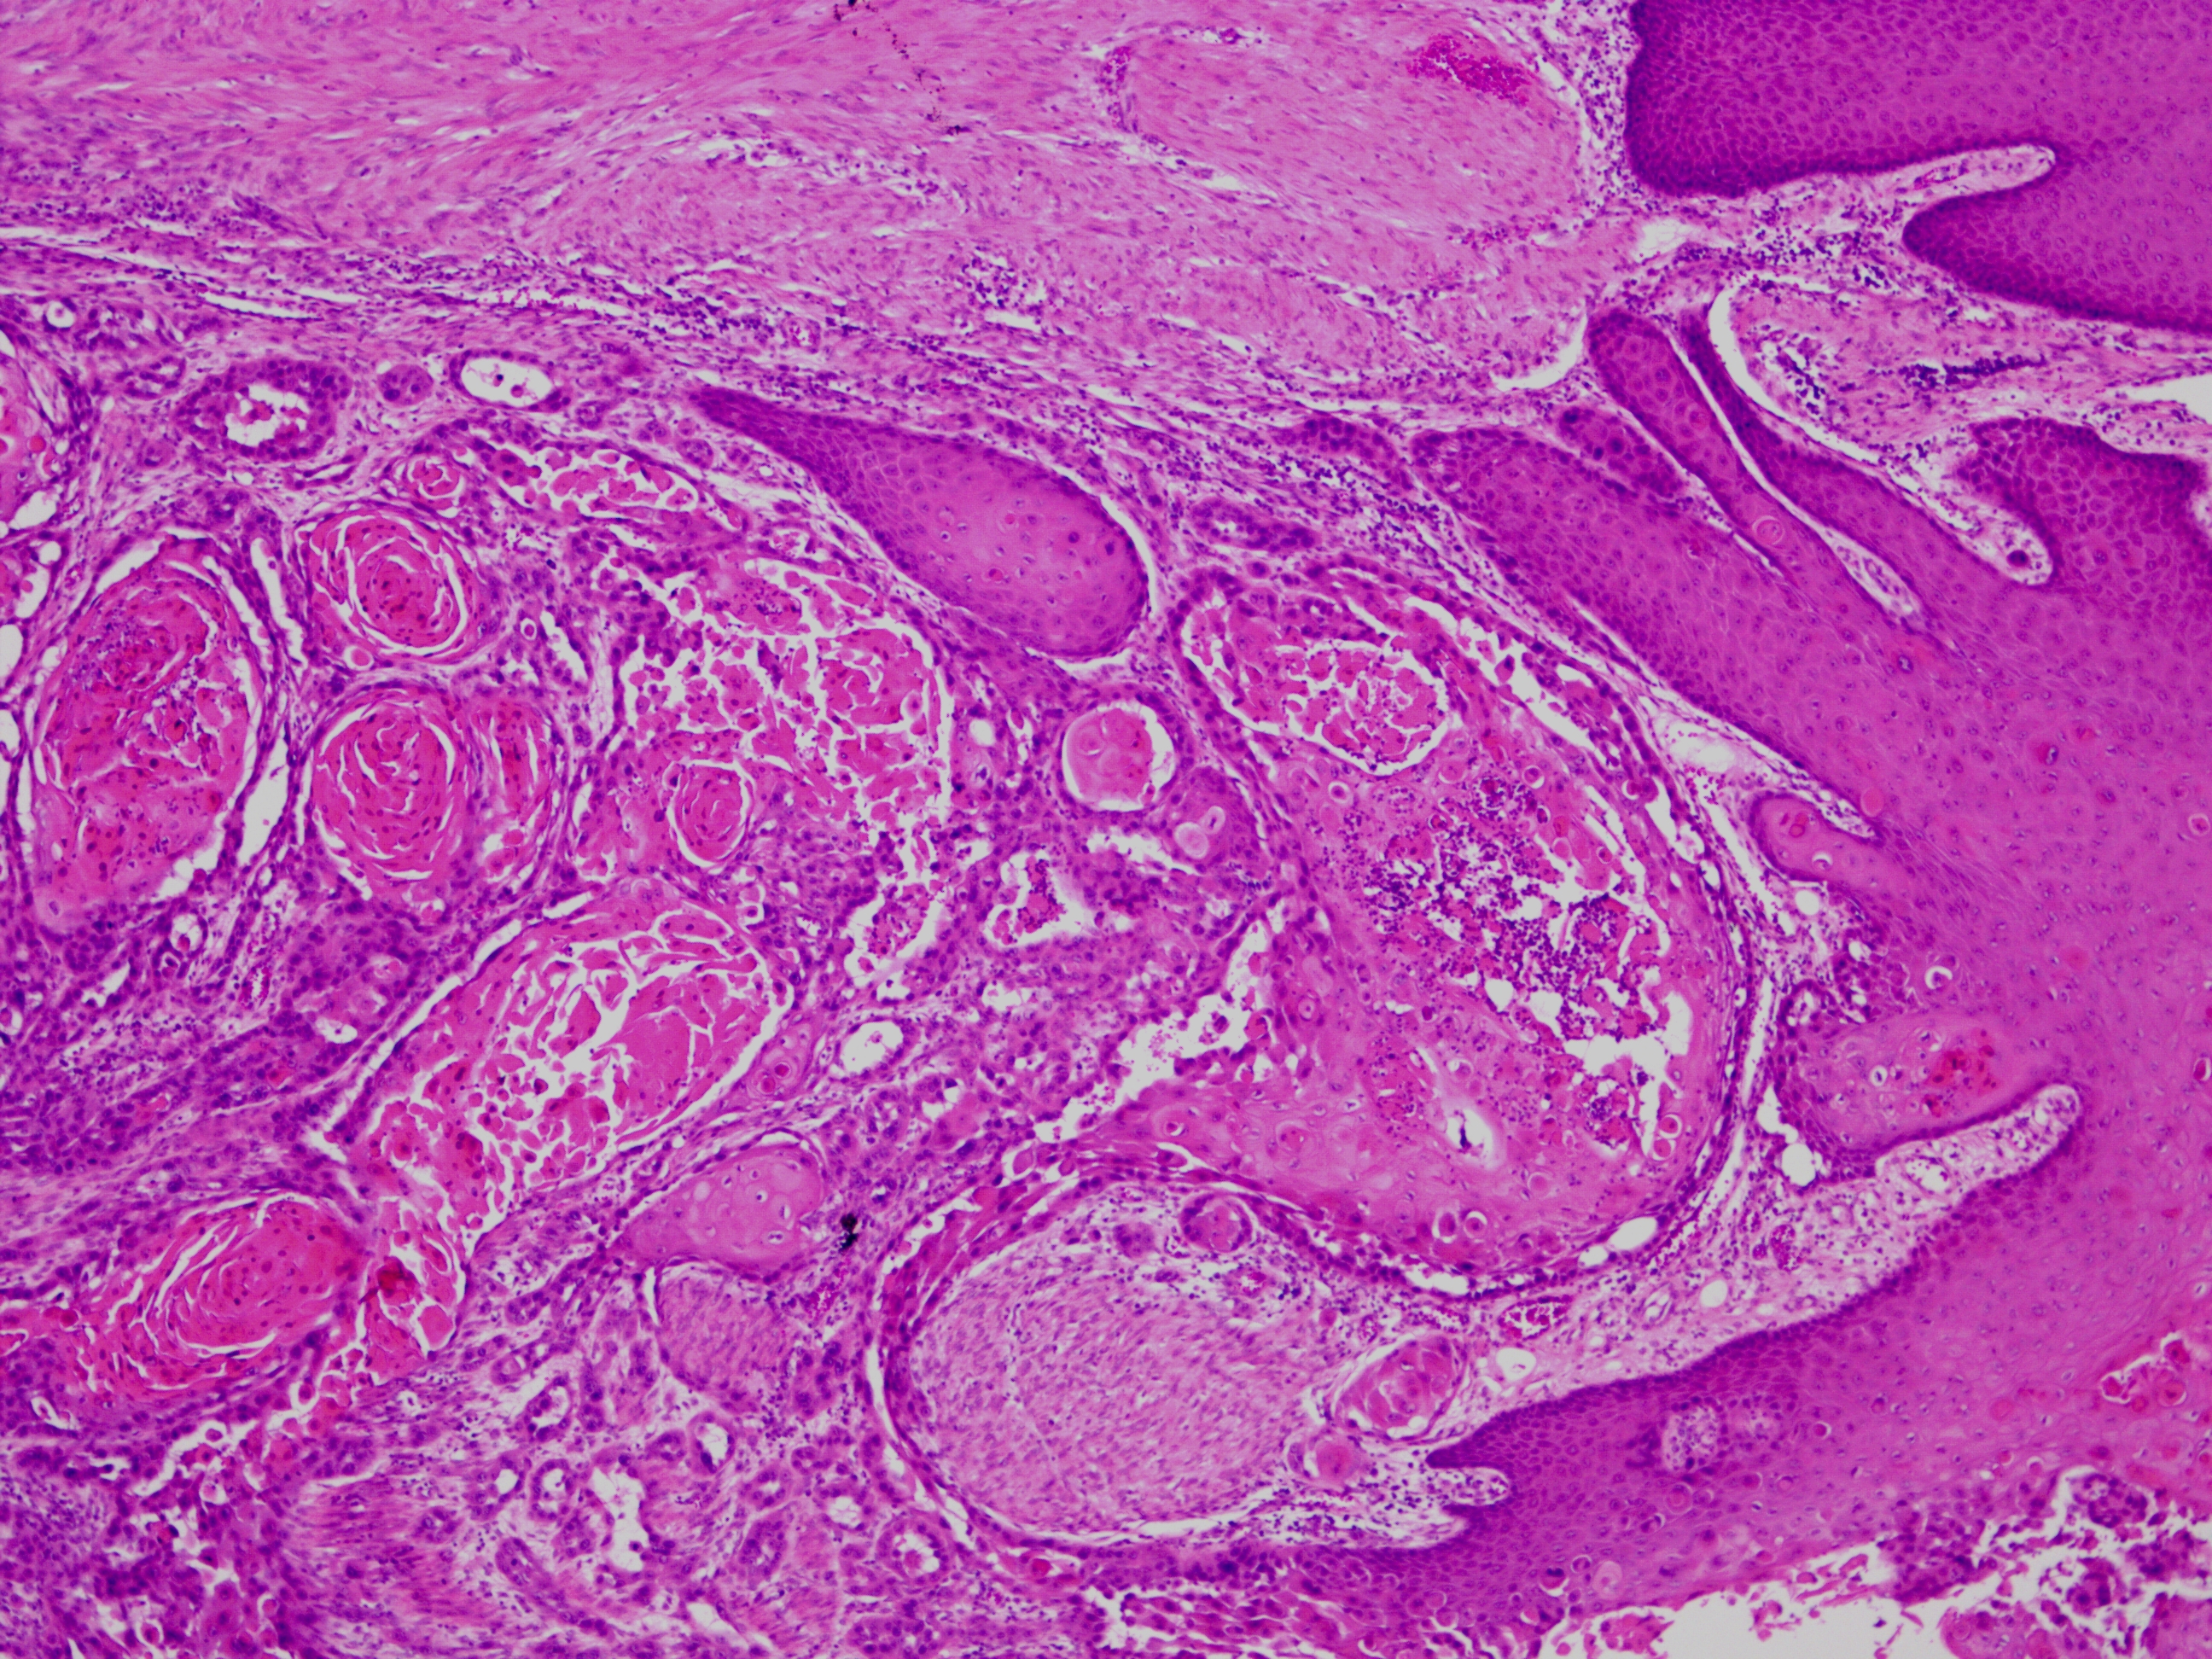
Figure 1. H&E, total magnification 40×.
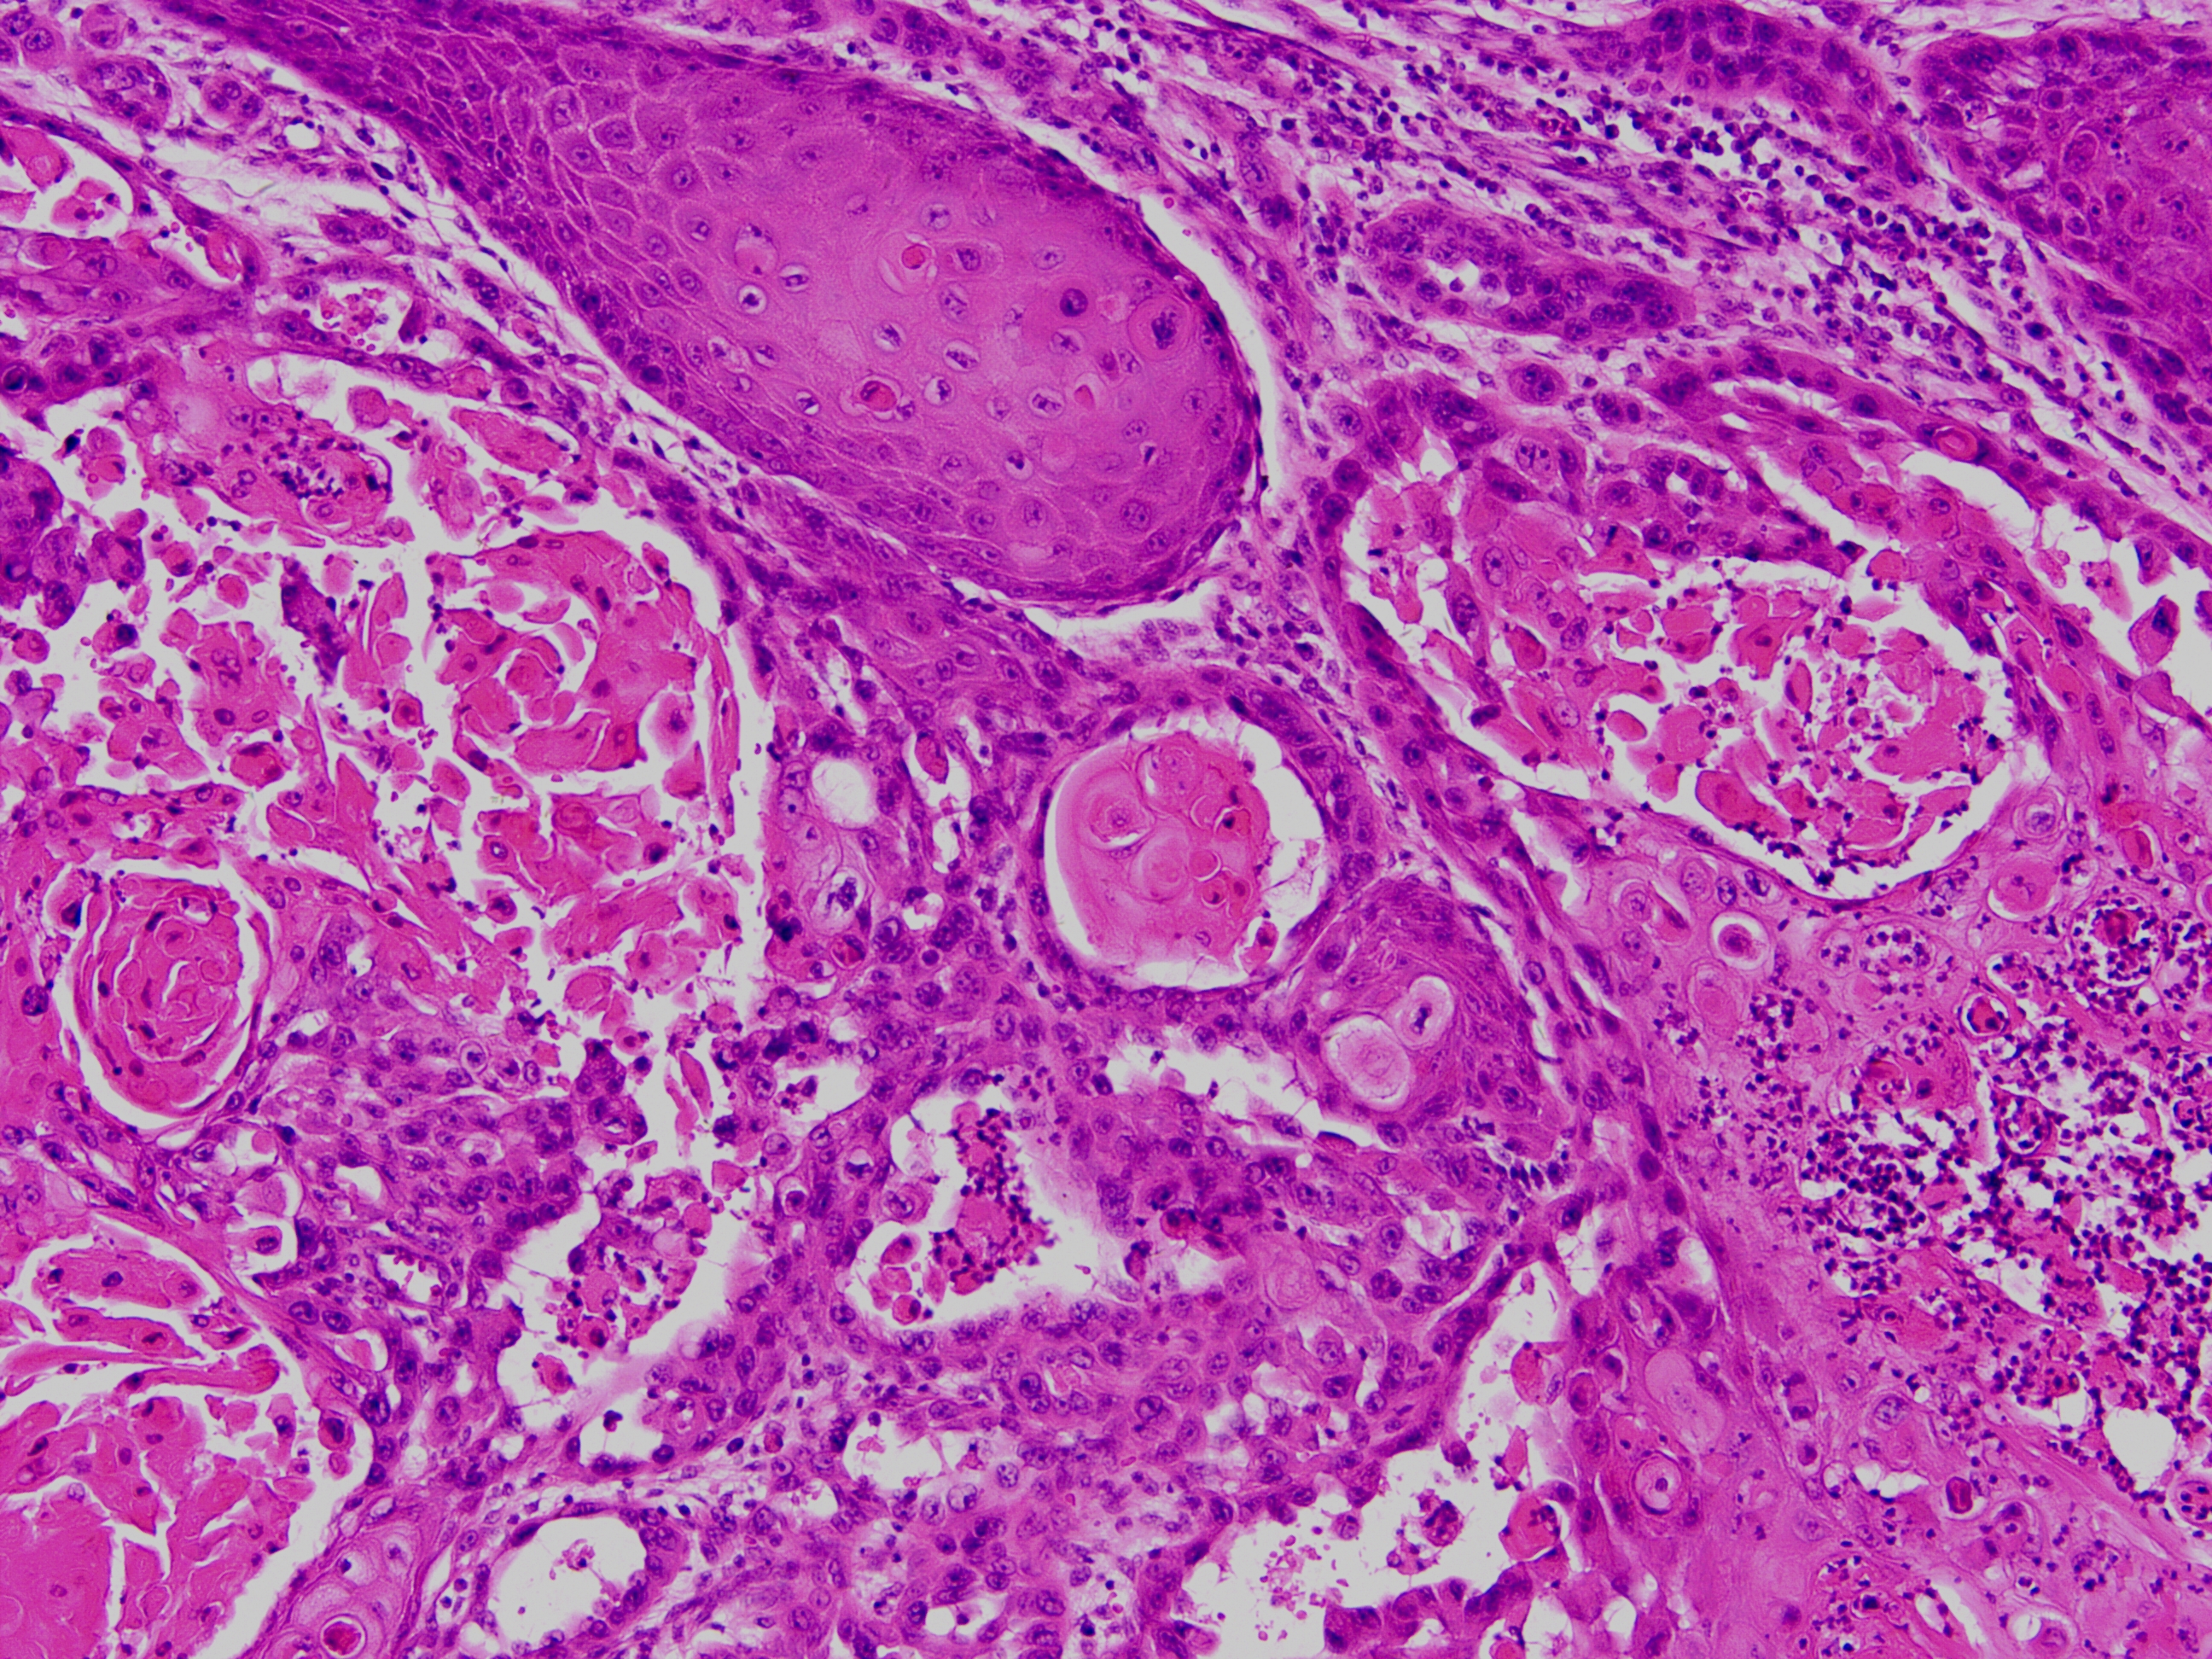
Figure 2. H&E, total magnification 100×.
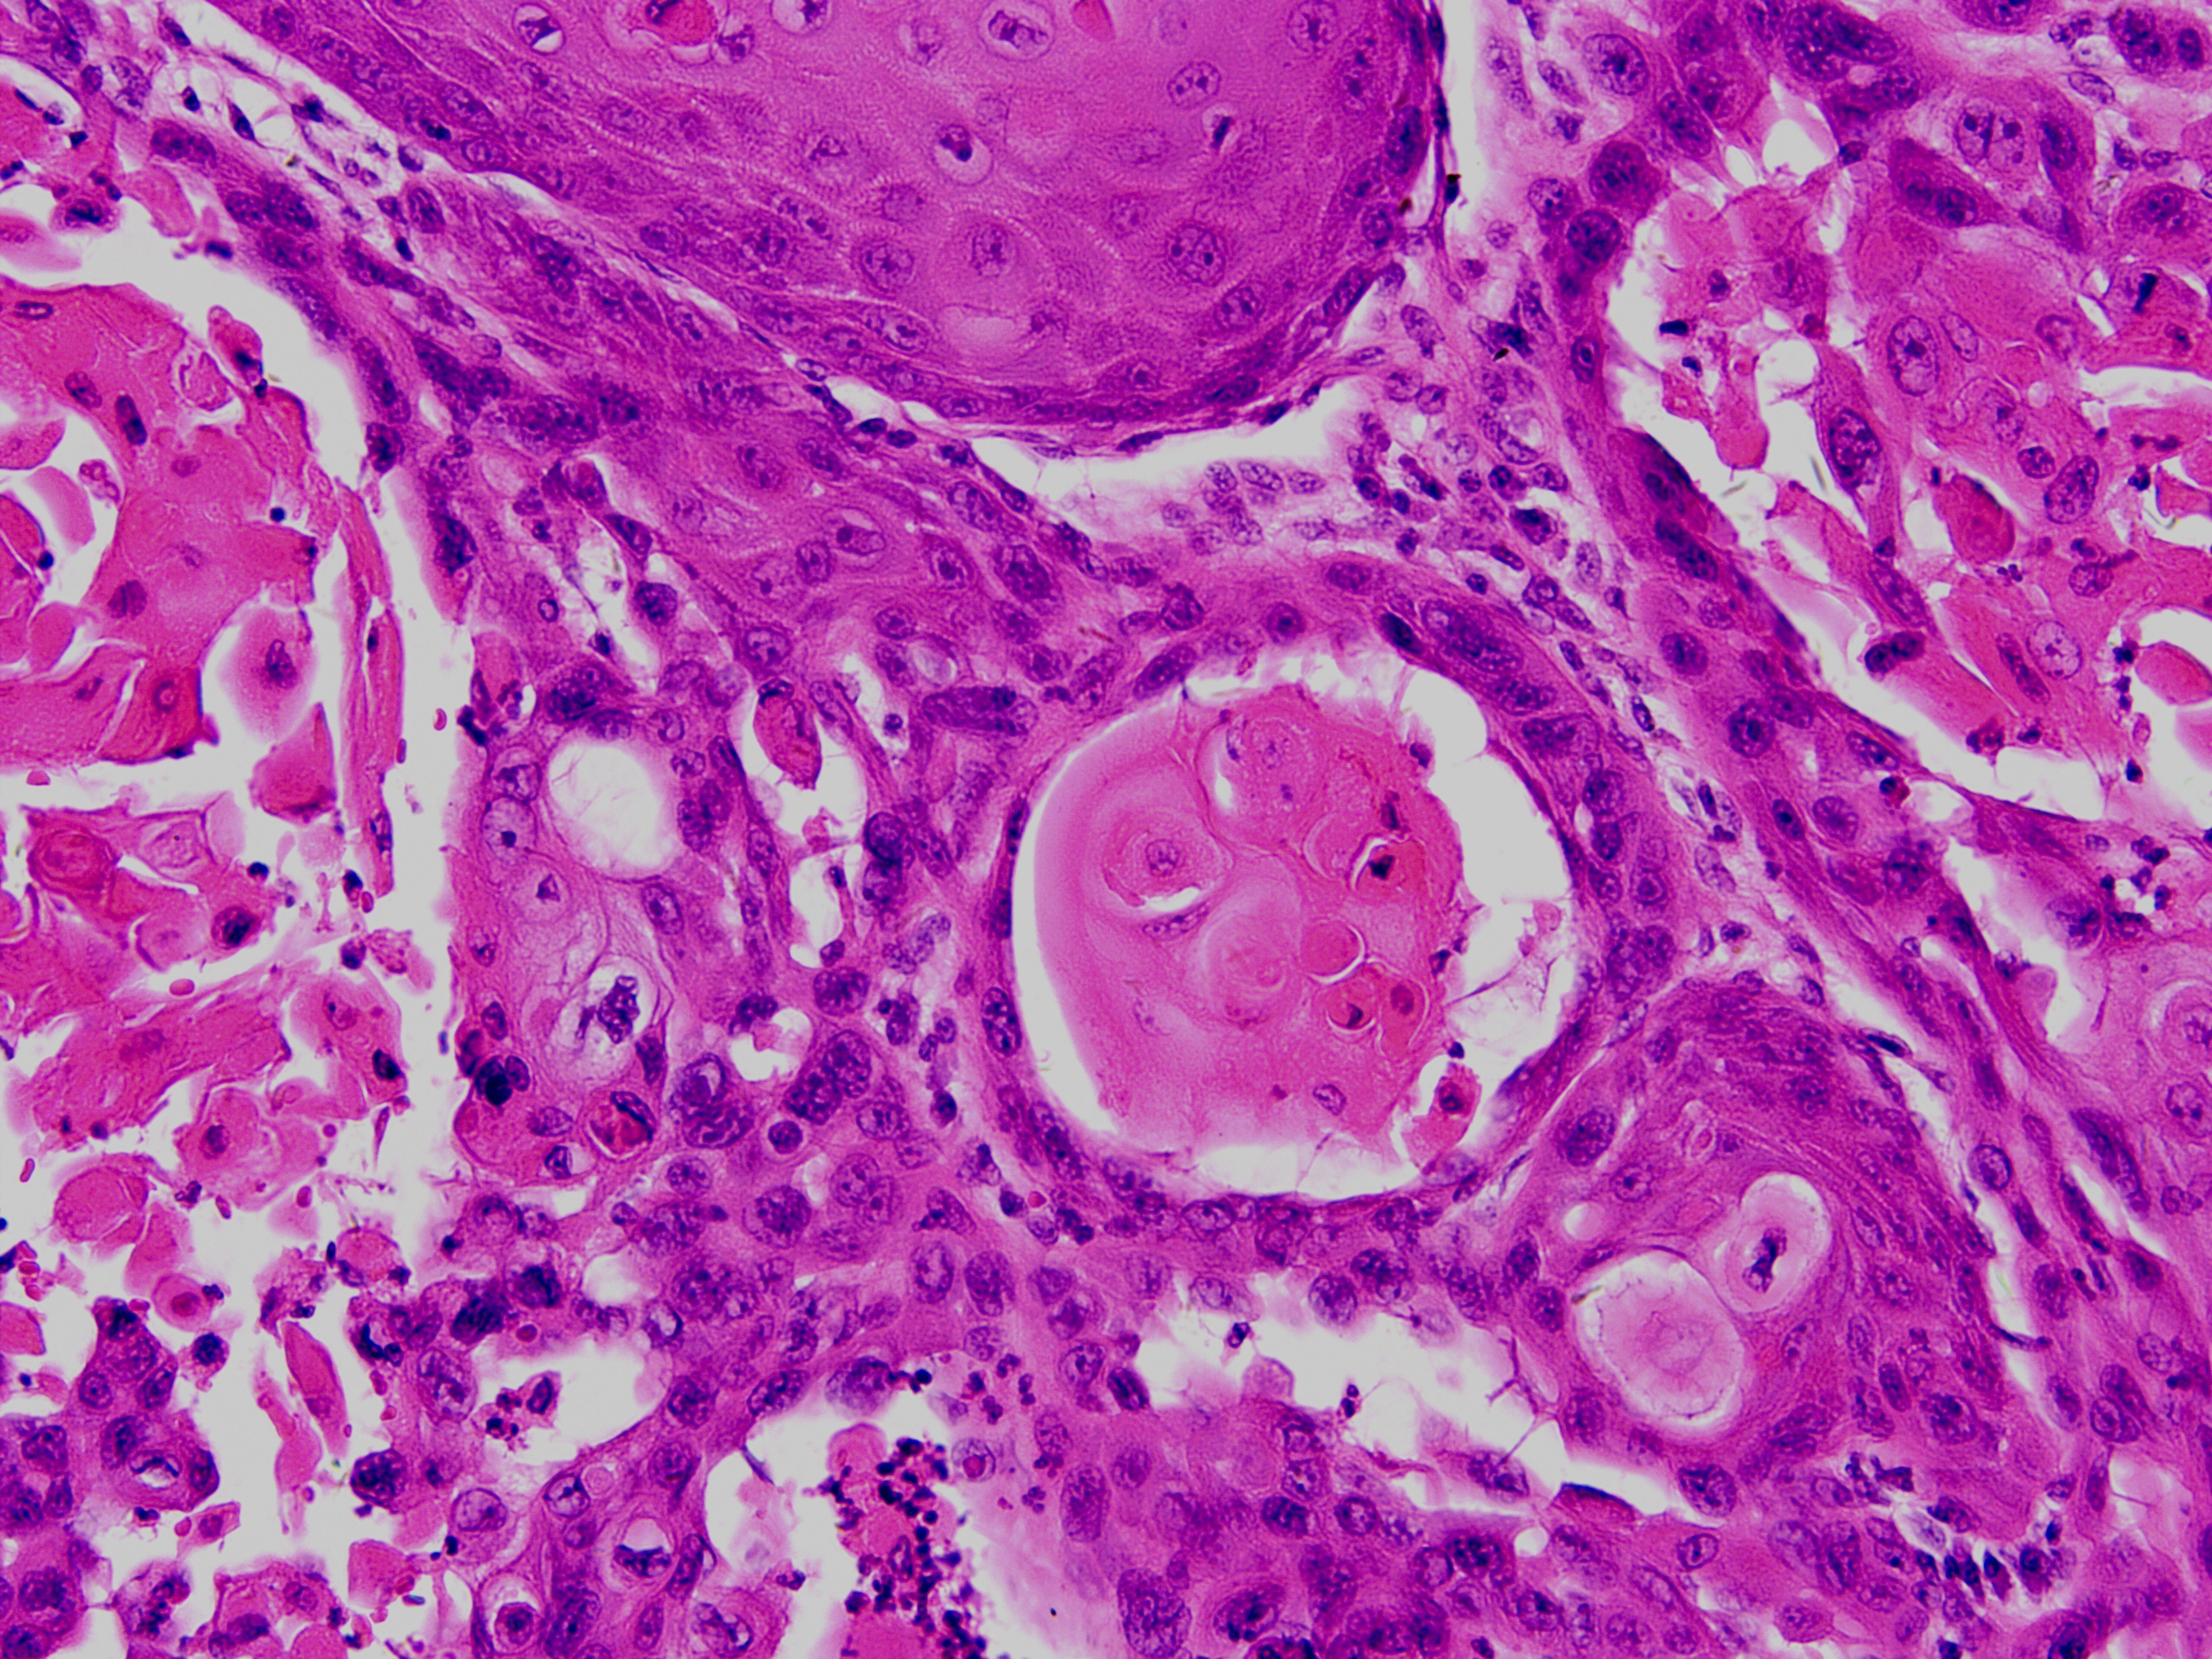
Figure 3. H&E, total magnification 200×.
Formalin-fixed, paraffin-embedded tissue from the gingiva or jaw, stained with H&E; three views of one area from the lesion.
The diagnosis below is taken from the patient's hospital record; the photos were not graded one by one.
The recorded diagnosis is squamous cell carcinoma, moderately differentiated.